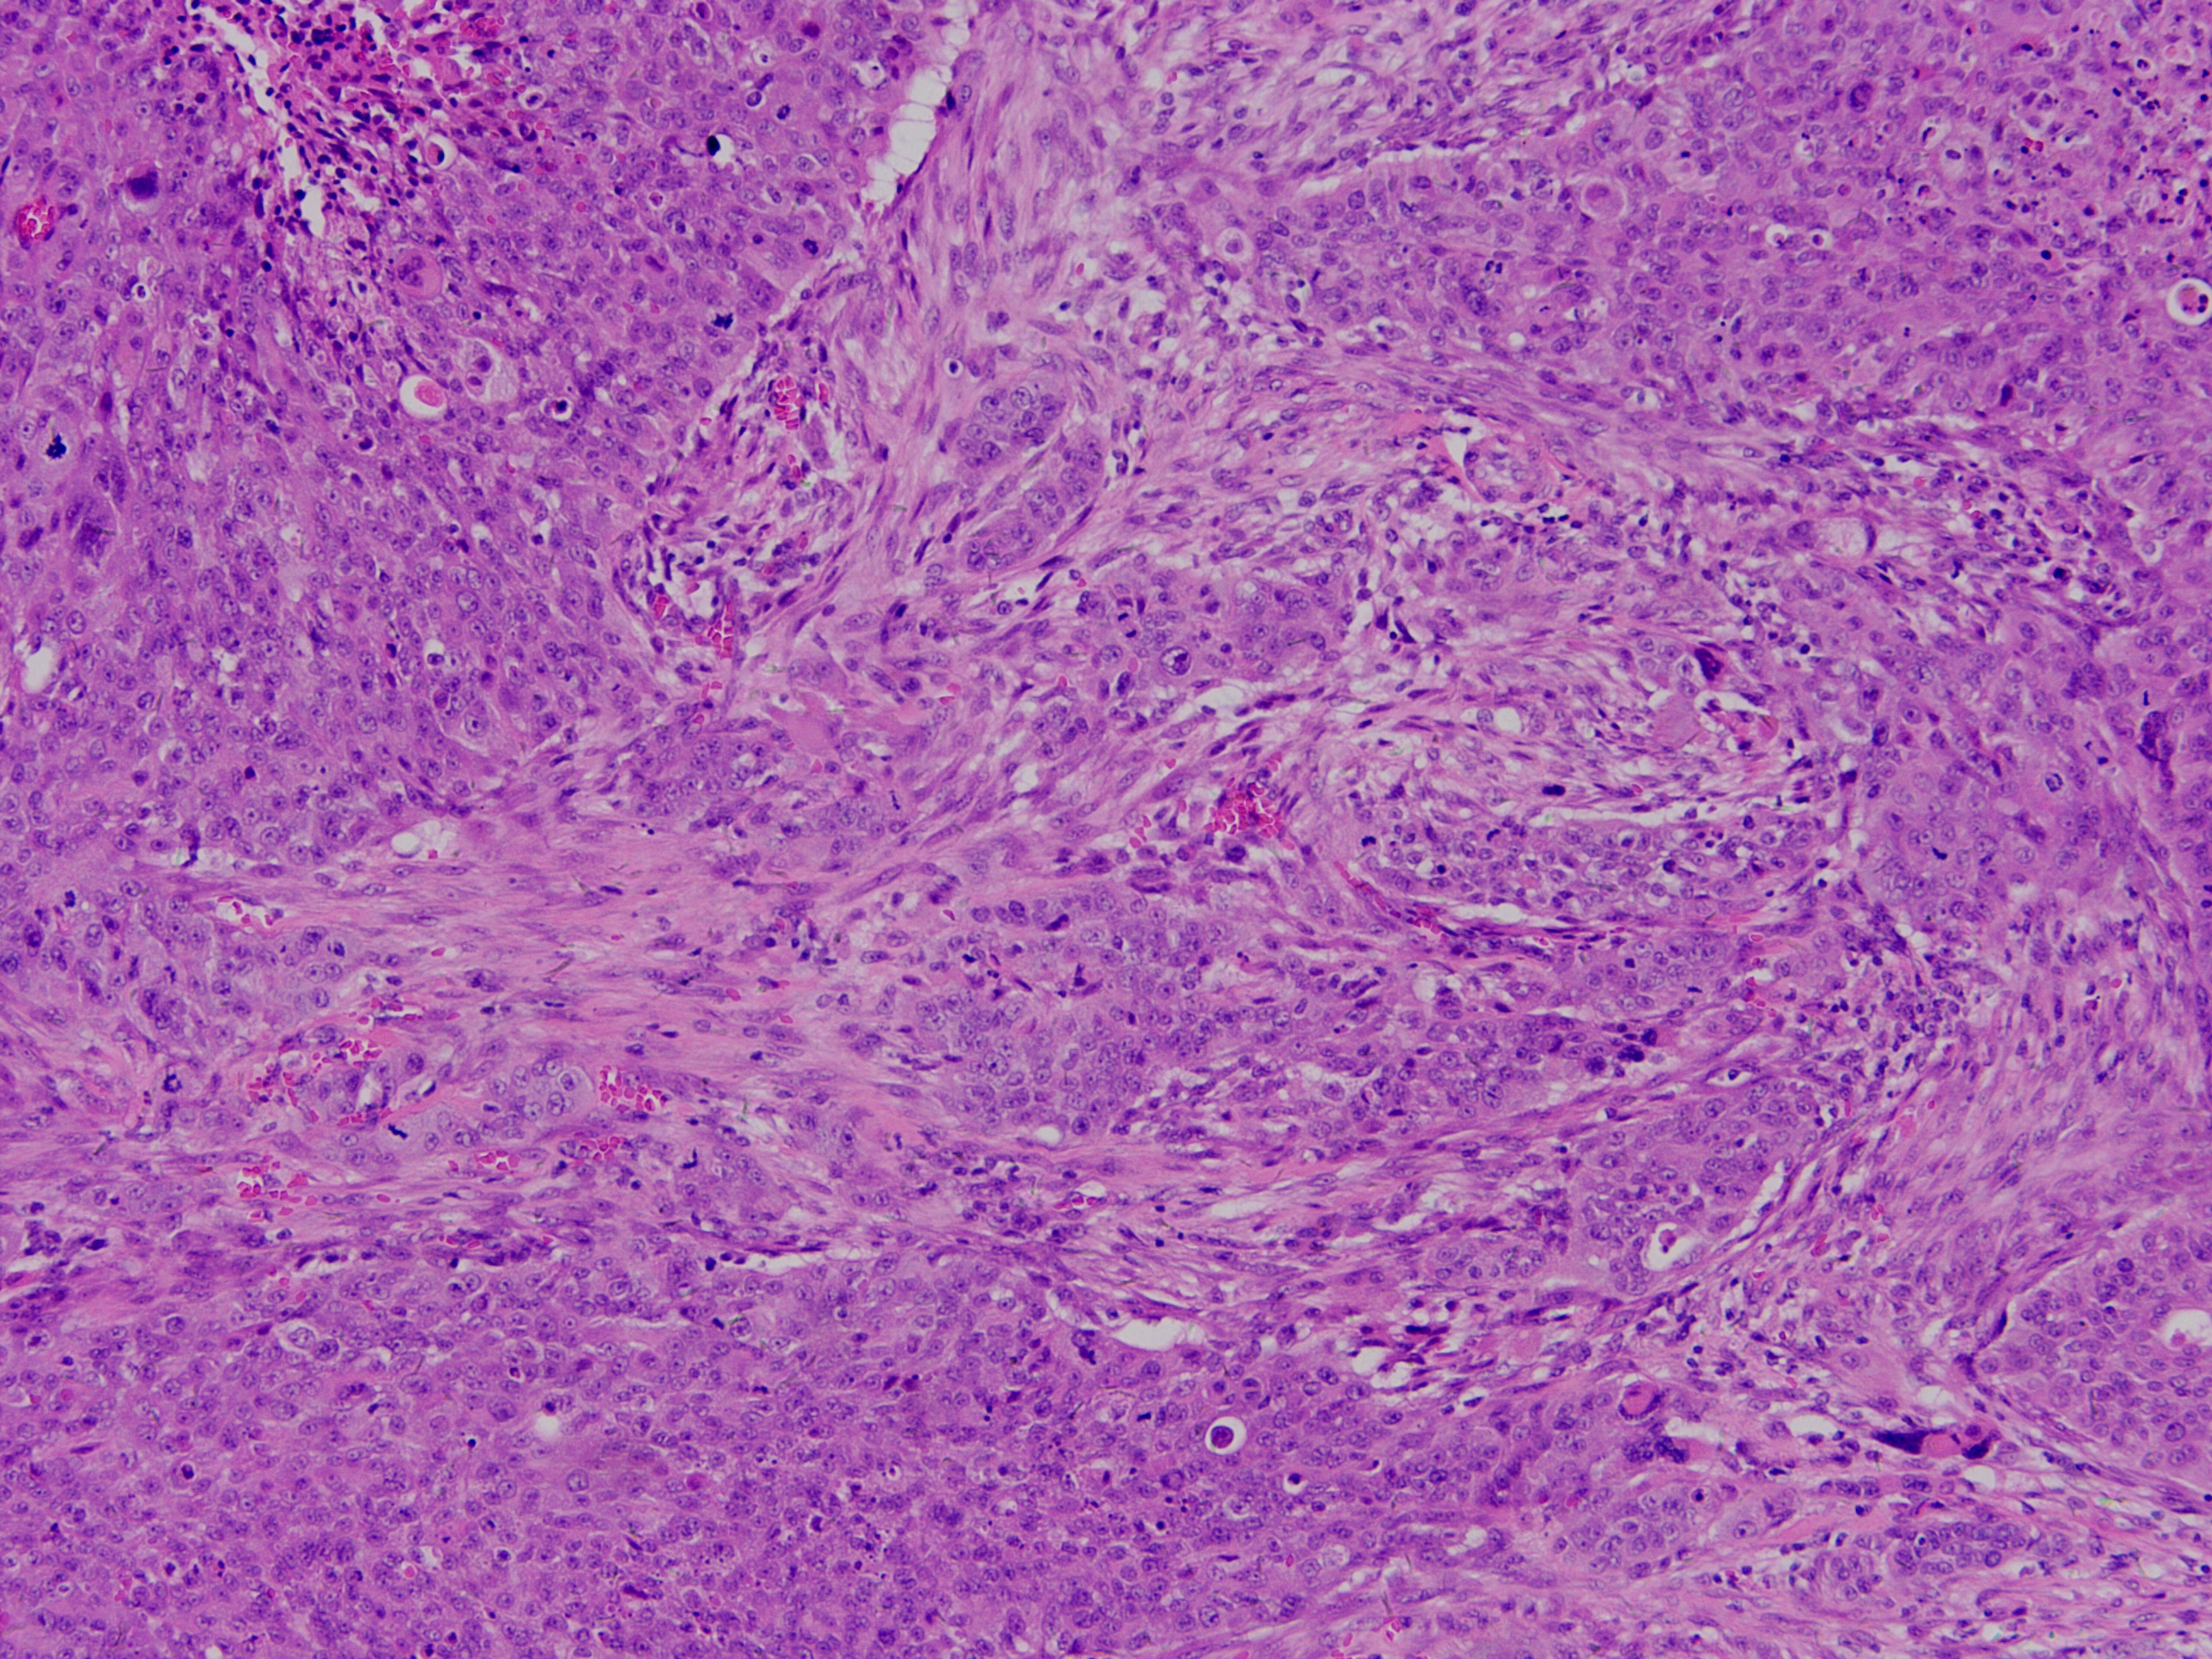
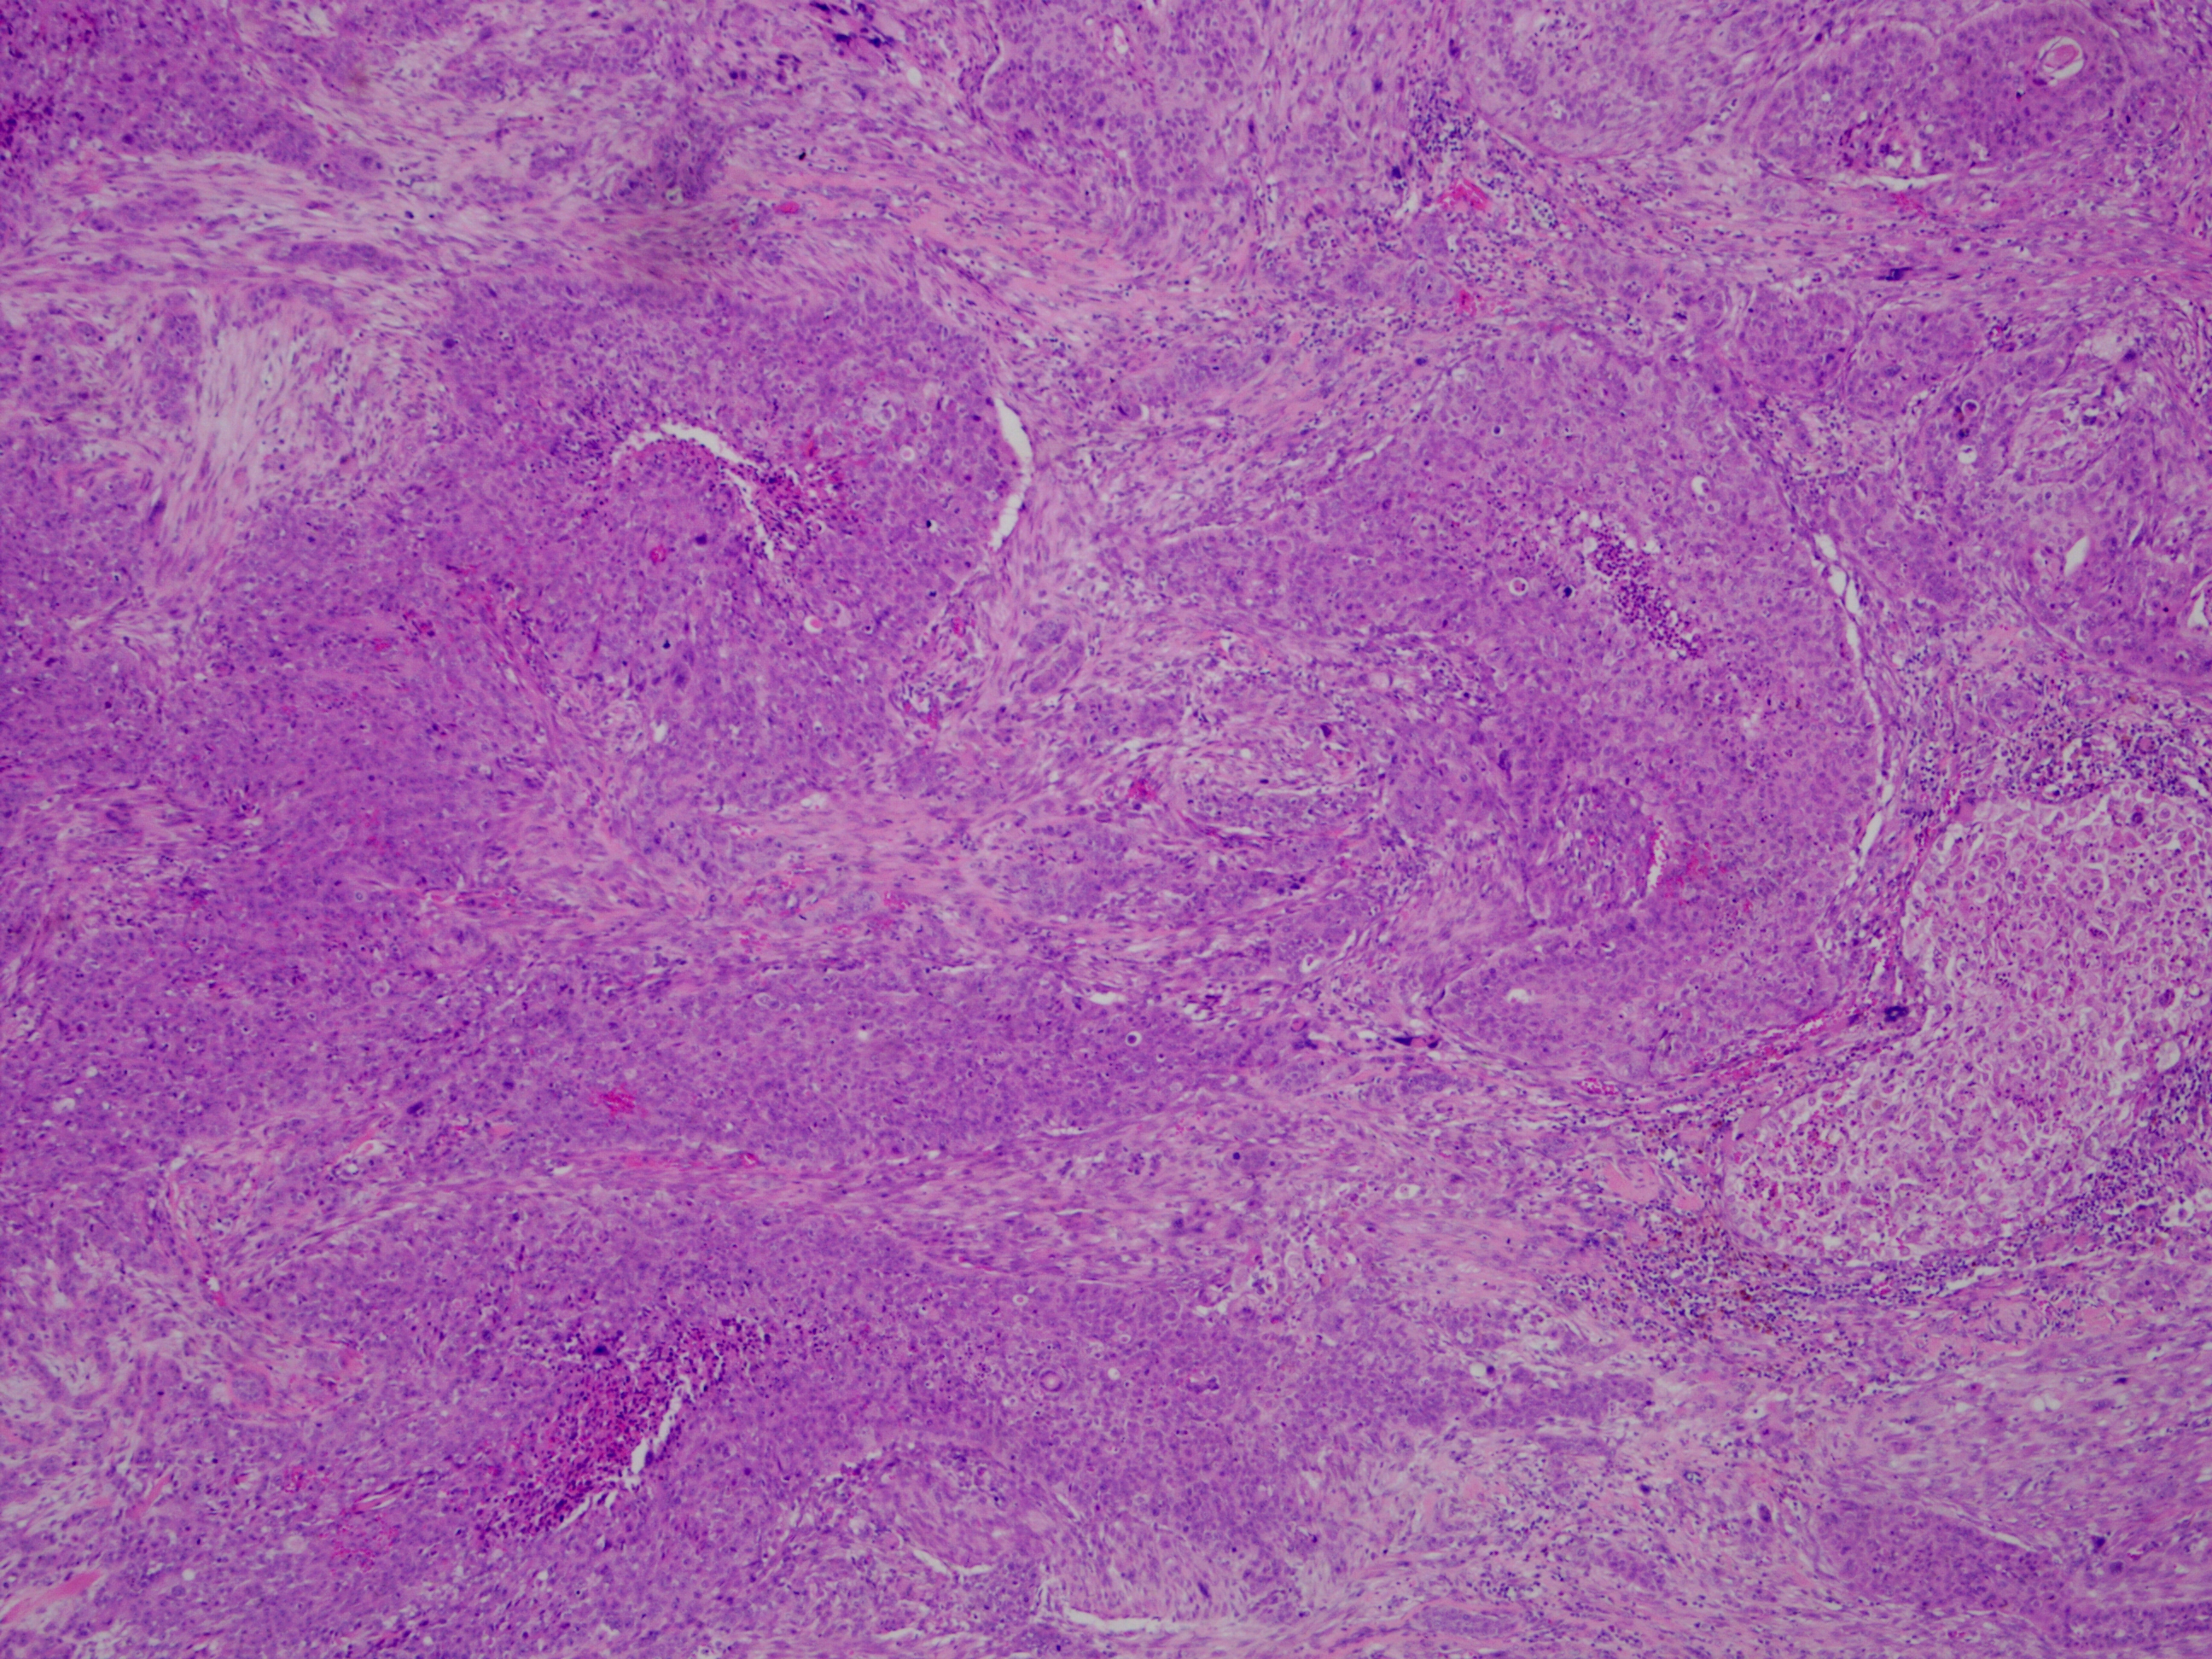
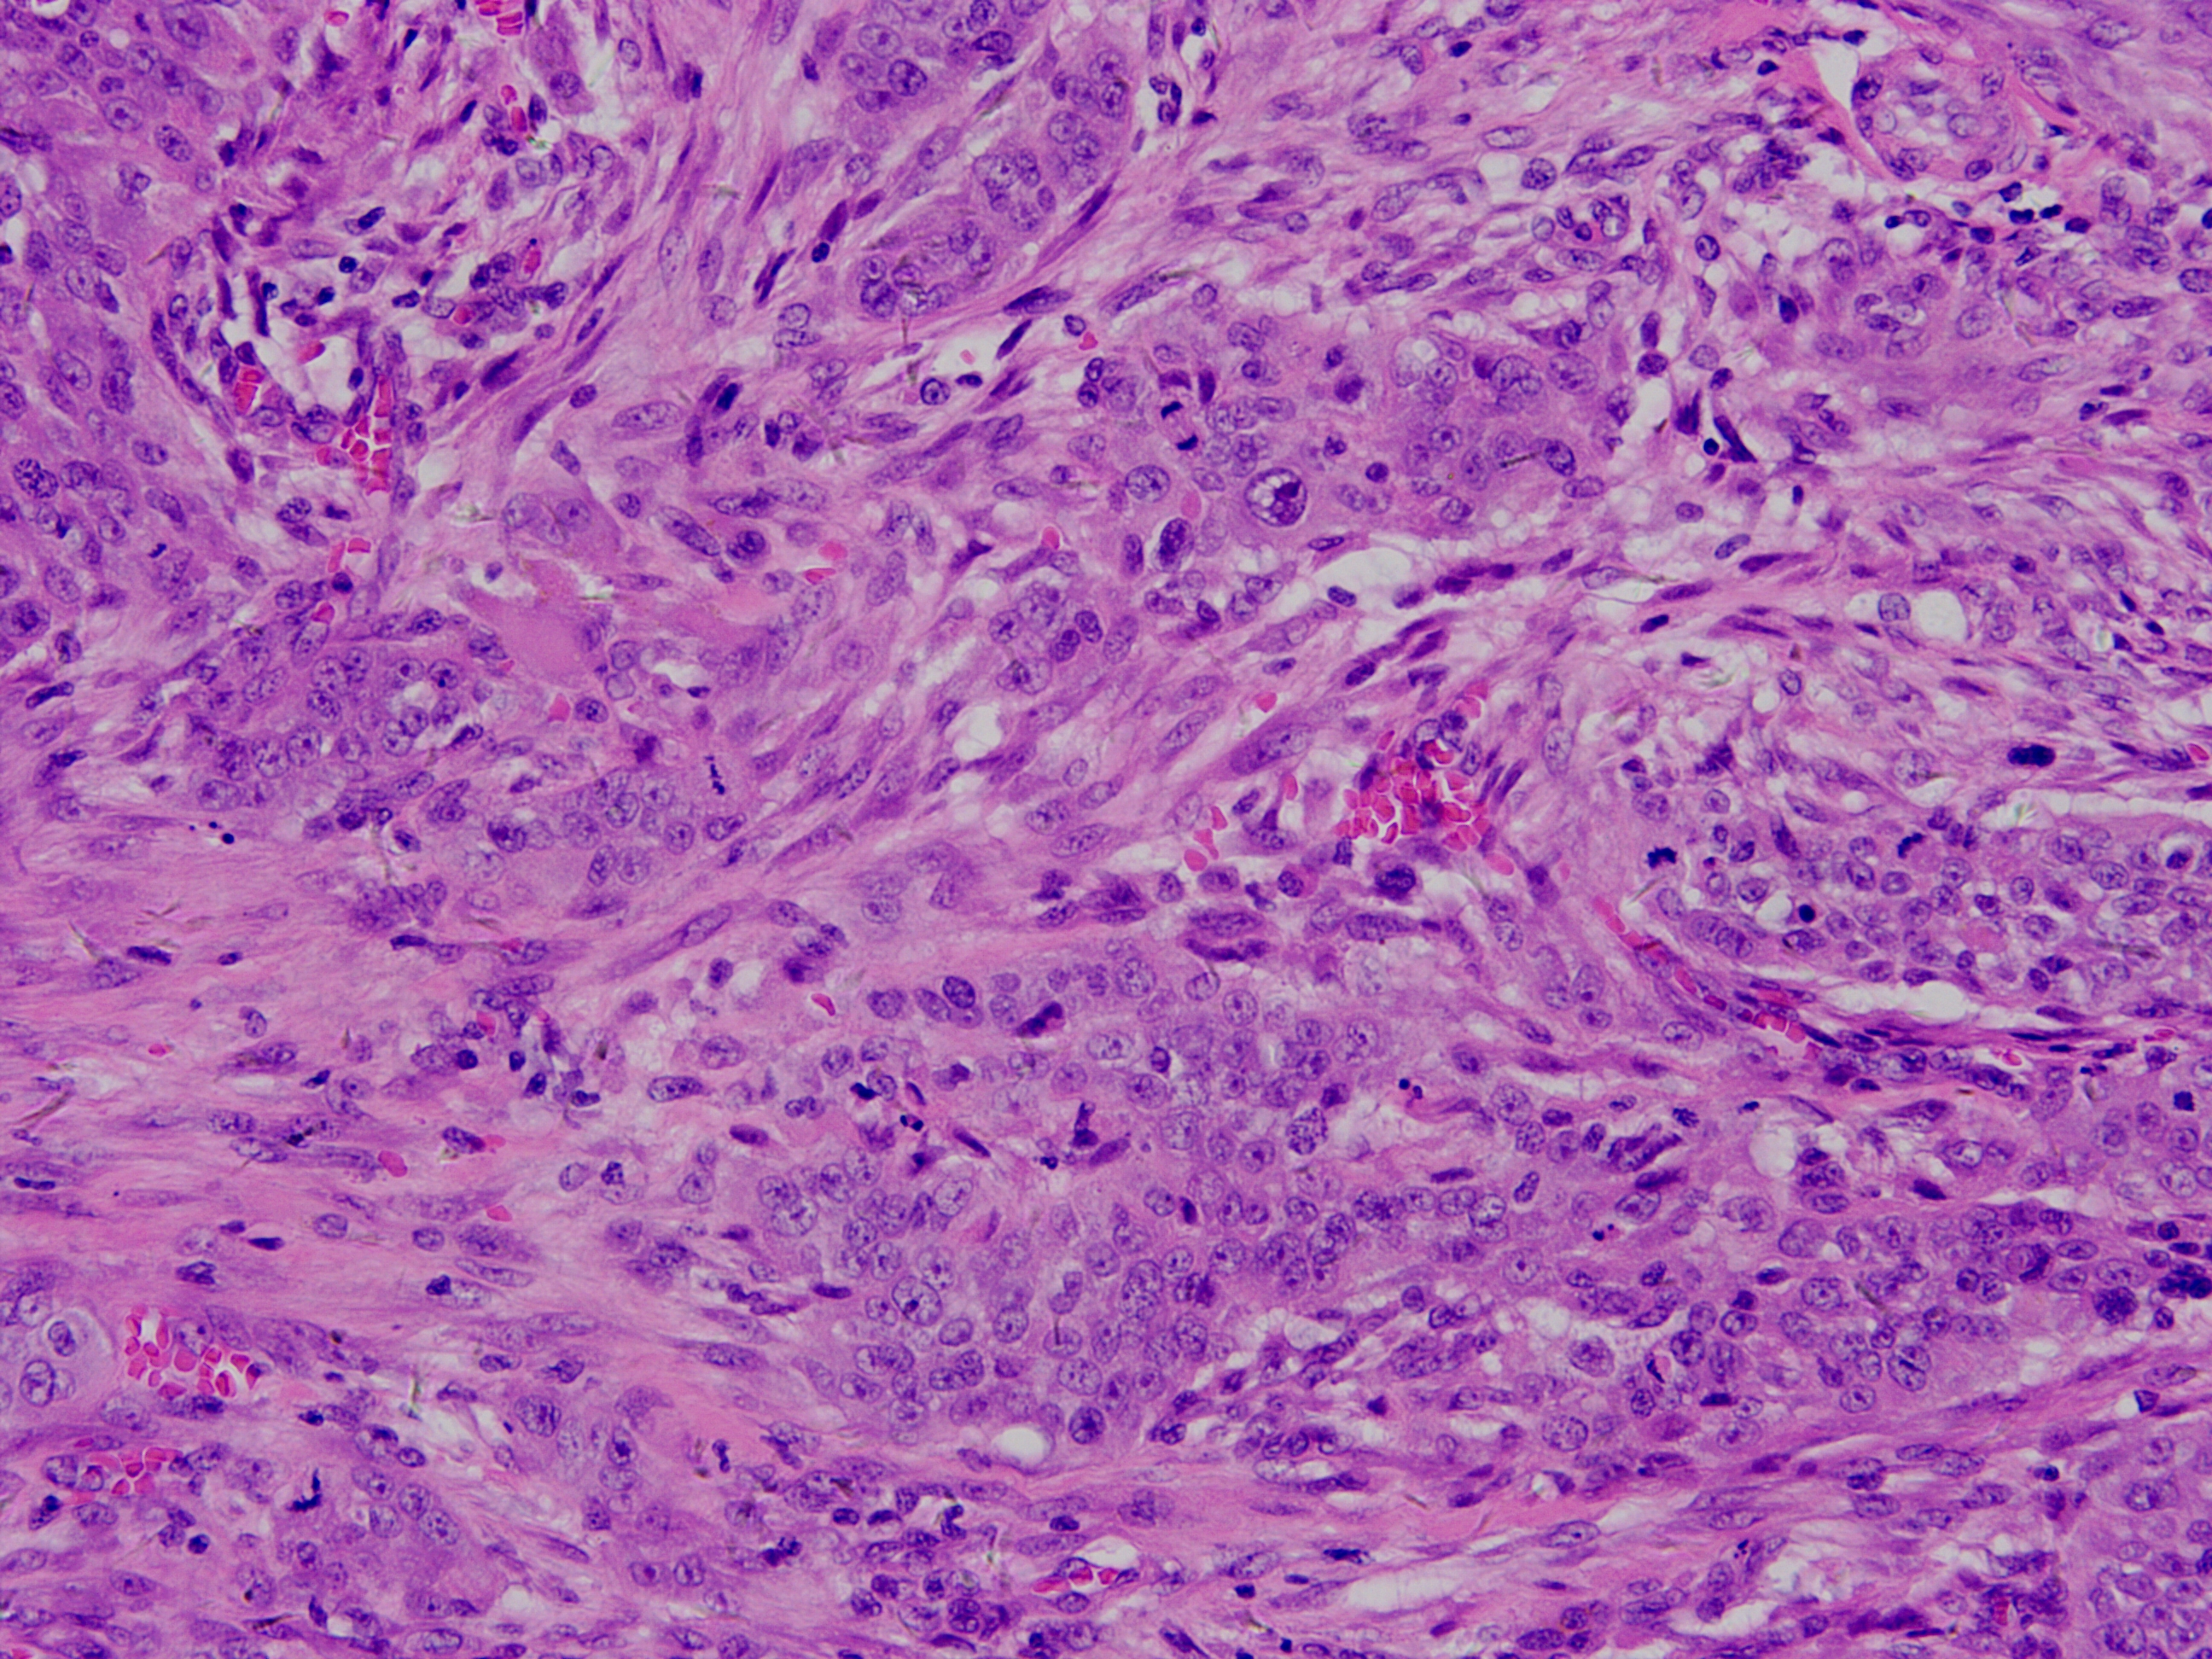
Paraffin section from the tongue, H&E: three microscope photos from the center of the lesion at ×100, ×40 and ×200, in that order.
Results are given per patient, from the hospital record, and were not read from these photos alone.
Pathology gave a diagnosis of squamous cell carcinoma, moderately differentiated. The record notes perineural invasion (PNI) and metastasis to head and neck lymph nodes. There is no record of intravascular tumor emboli. The resection margin was clear of tumor.